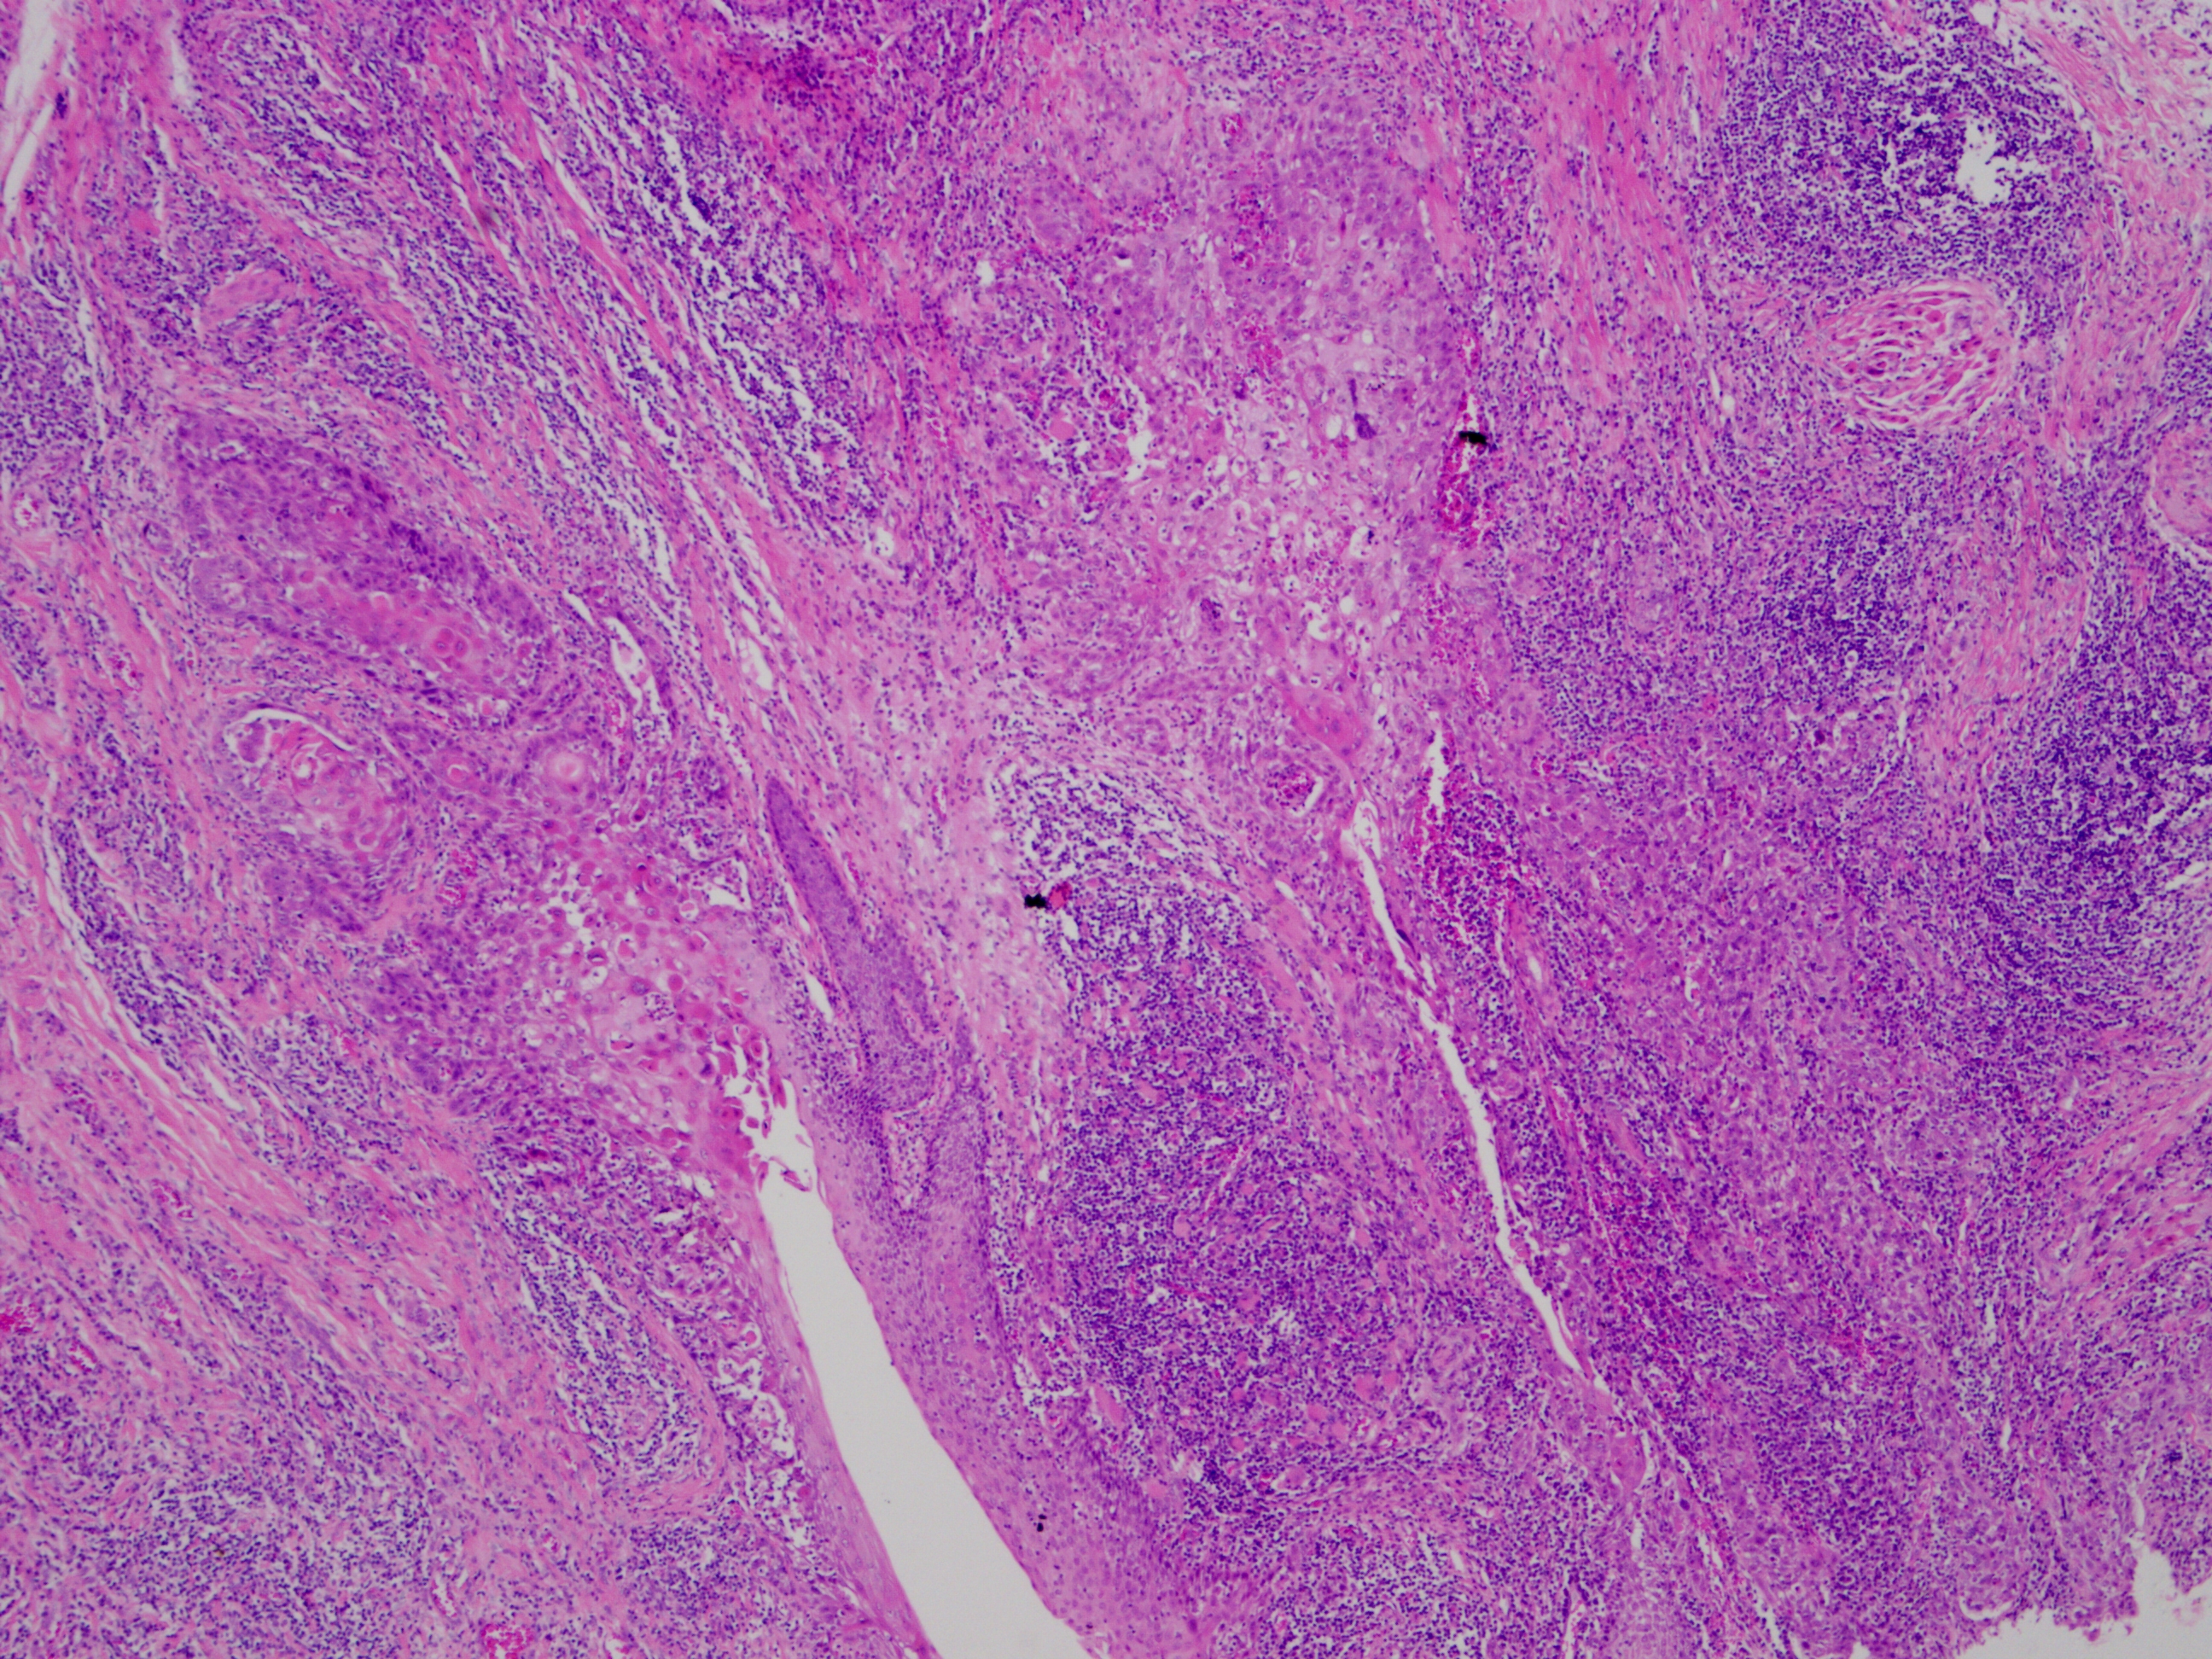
Figure 1. H&E, total magnification 40×.
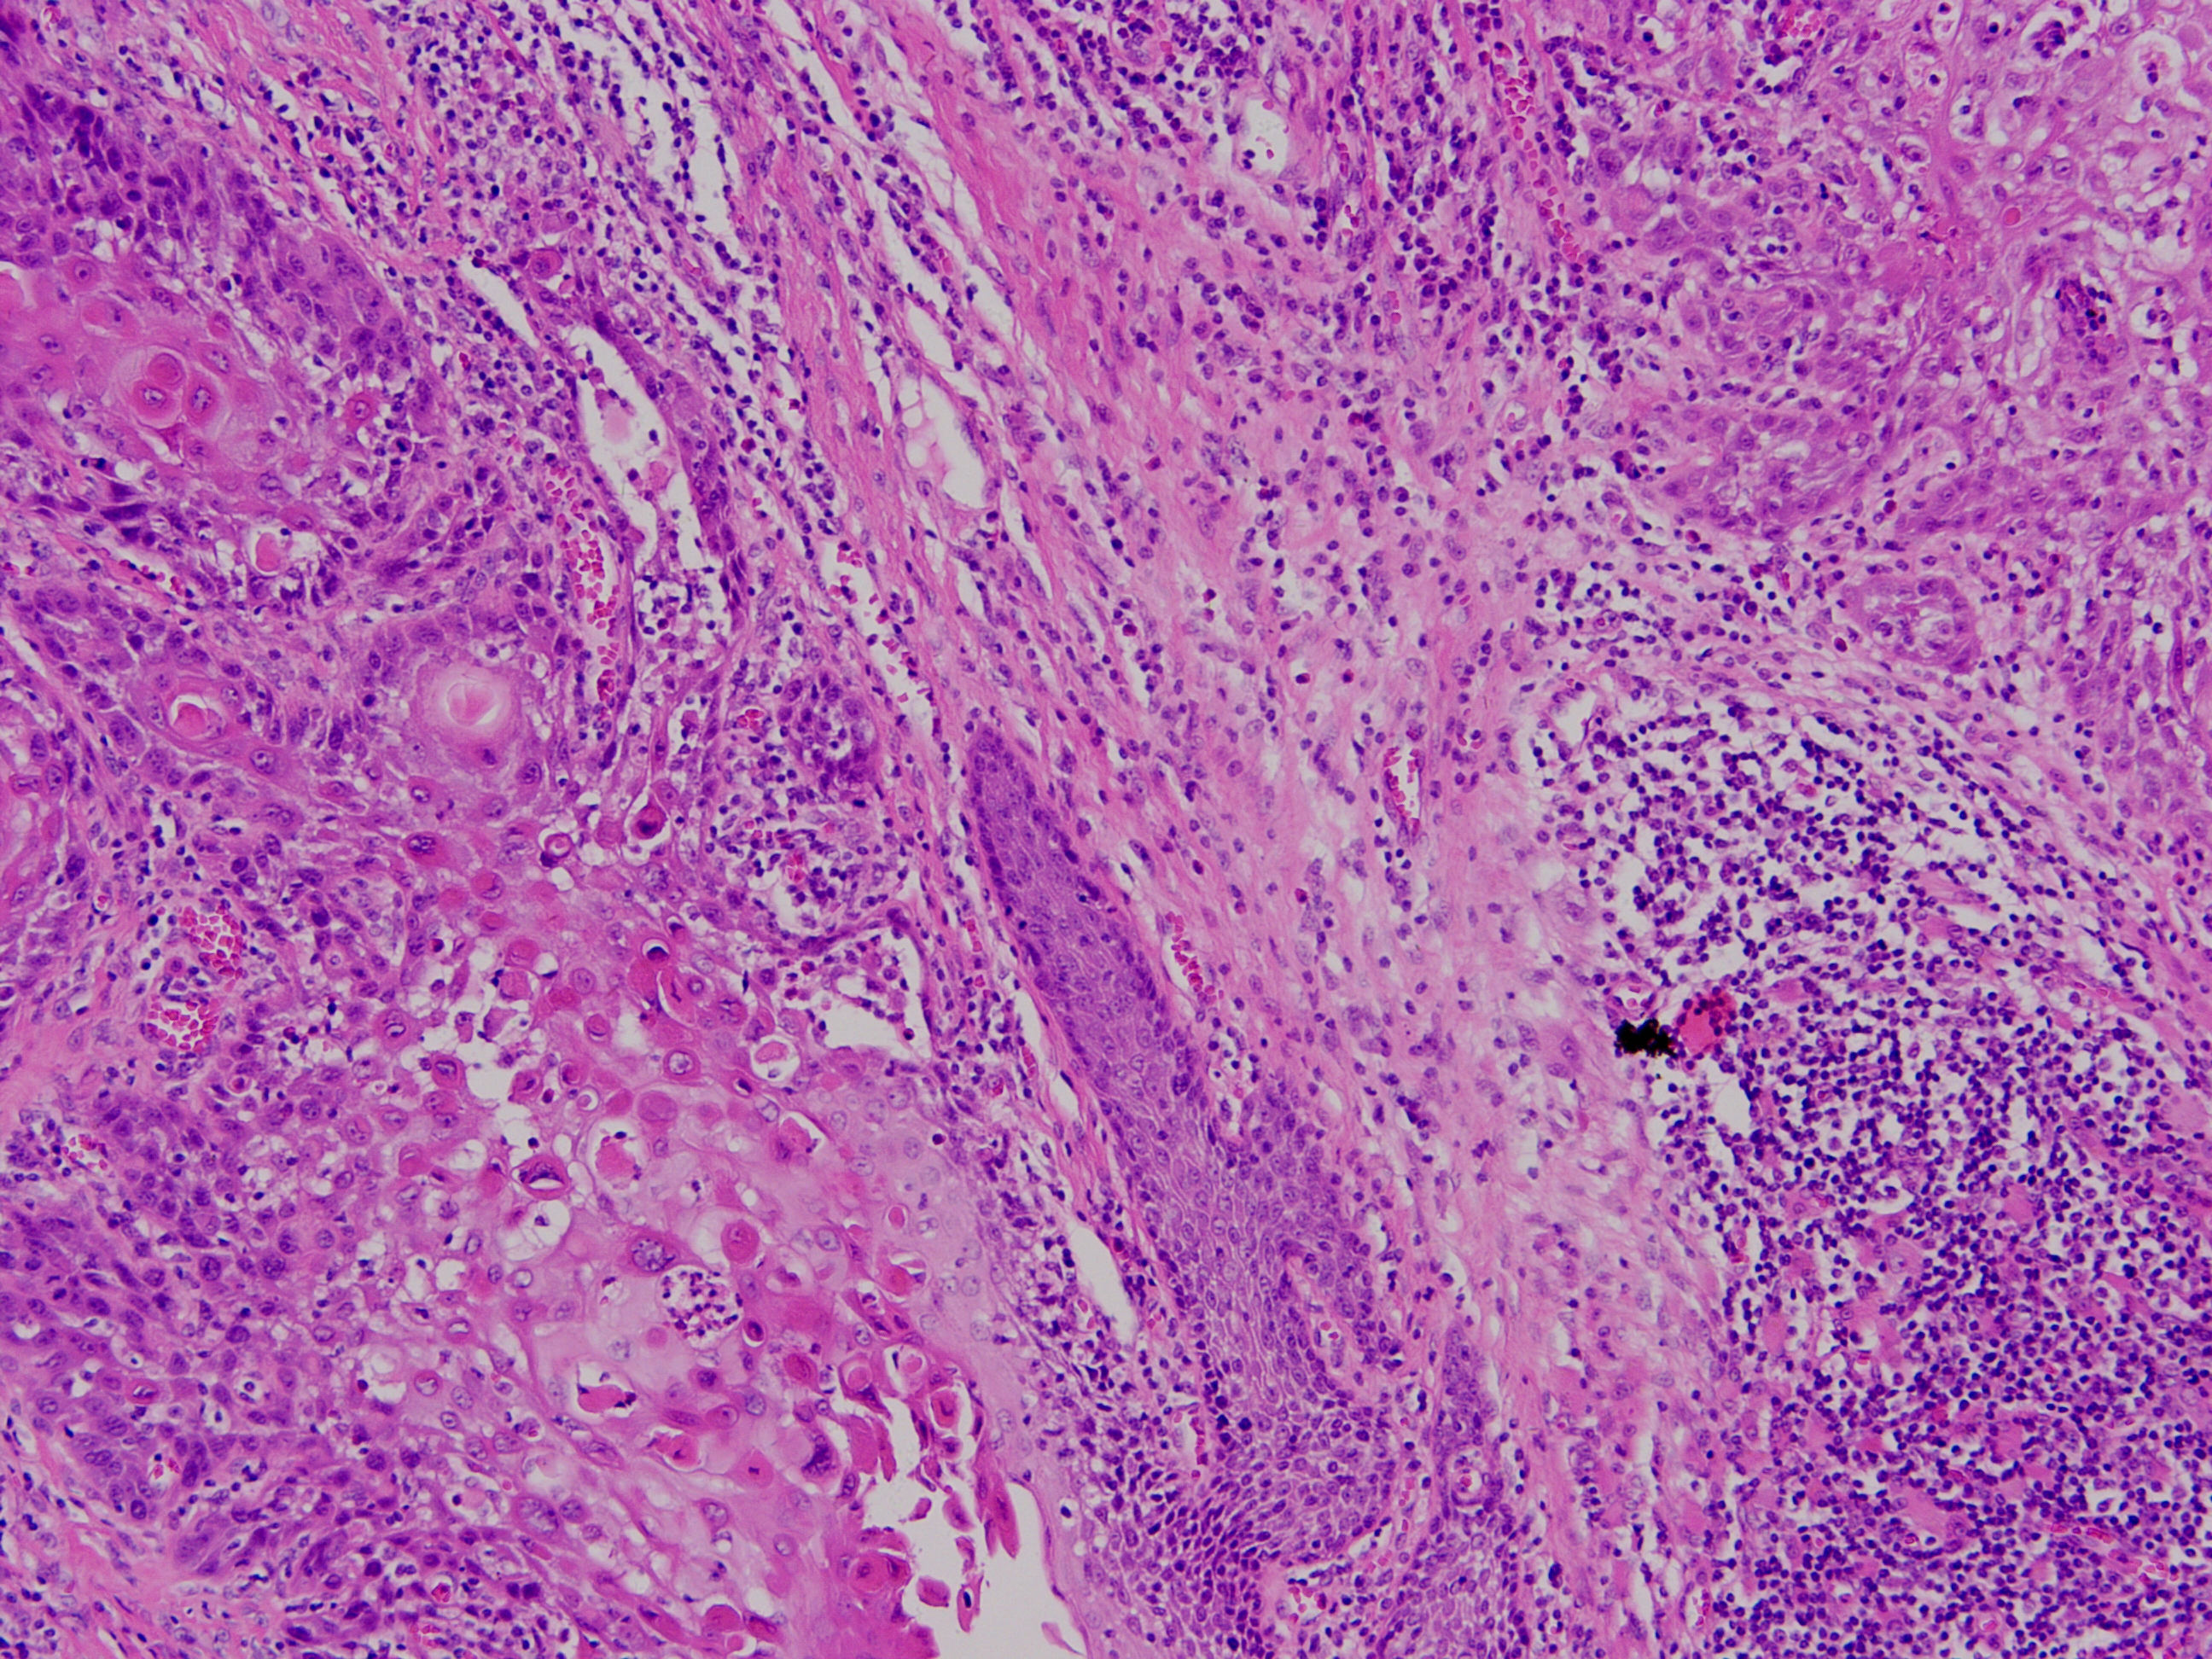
Figure 2. H&E, total magnification 100×.
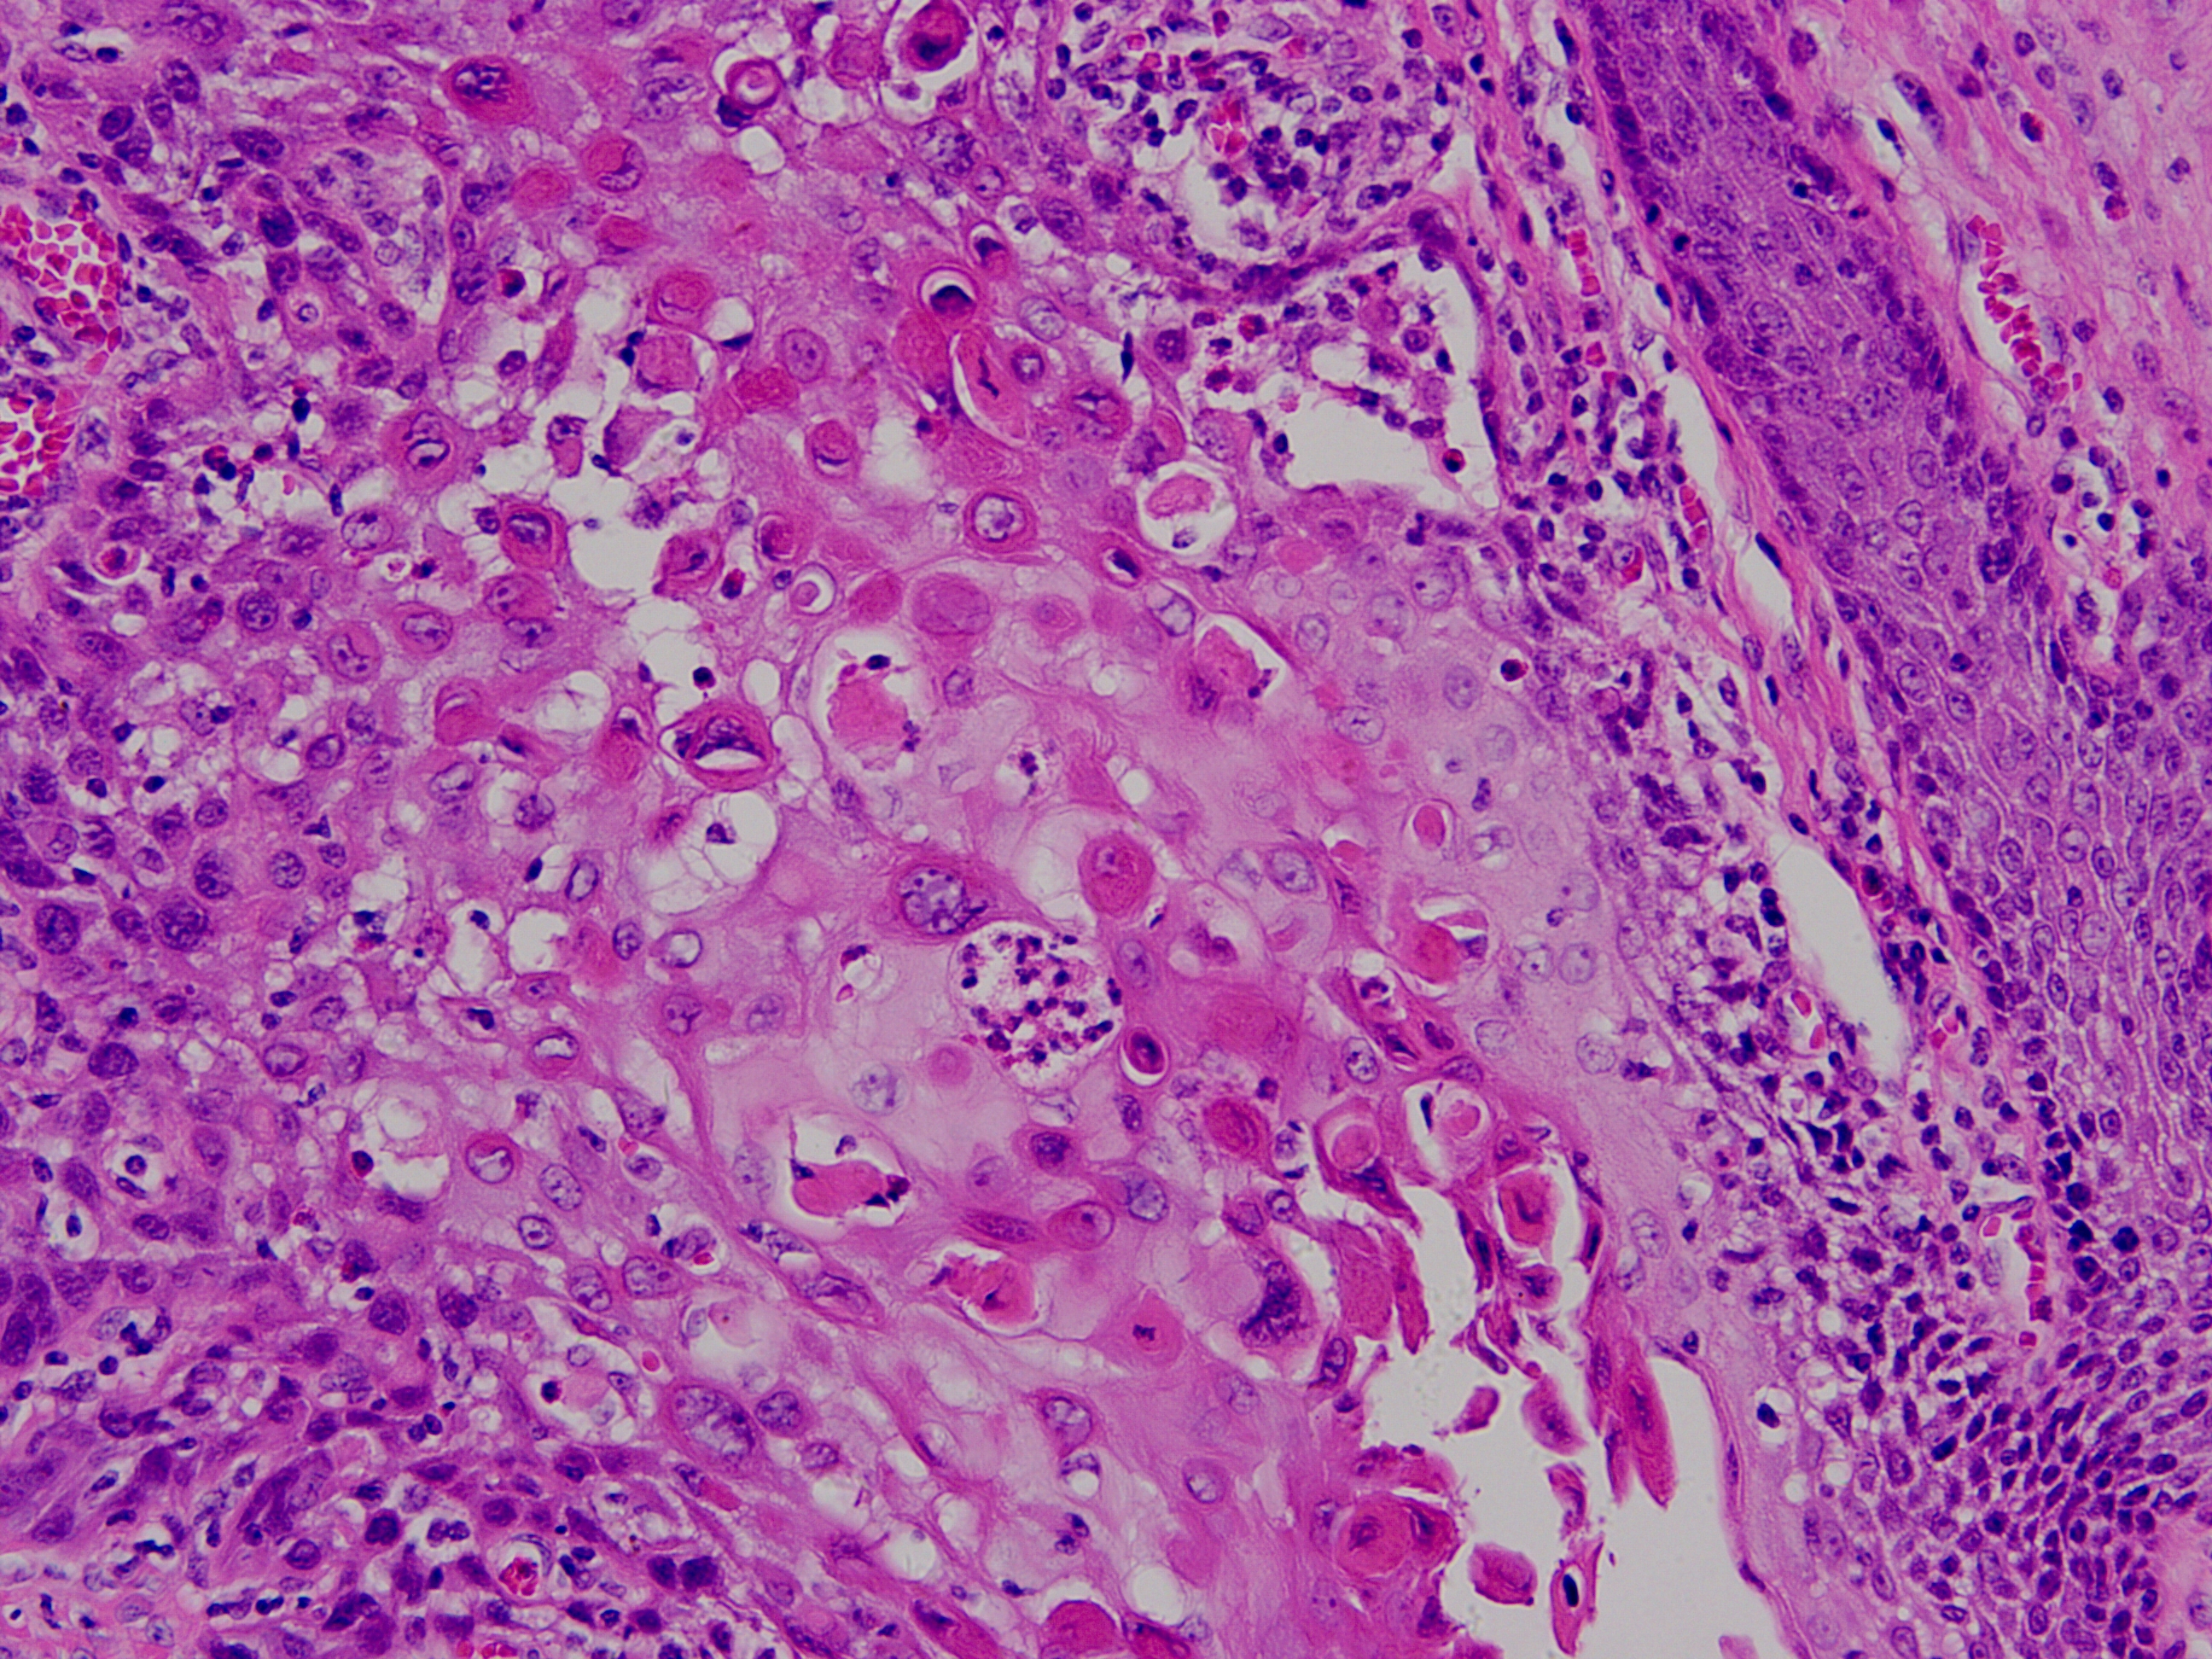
Figure 3. H&E, total magnification 200×.
Paraffin section from the inner cheek, H&E: three views of one area from the central part of the tumor.
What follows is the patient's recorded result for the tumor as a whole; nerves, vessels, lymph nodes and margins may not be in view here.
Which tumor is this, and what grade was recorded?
Squamous cell carcinoma (SCC), moderately differentiated.
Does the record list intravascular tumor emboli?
No.
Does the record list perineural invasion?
No, none was recorded.
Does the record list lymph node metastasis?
Yes, this was recorded.
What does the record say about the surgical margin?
Negative.